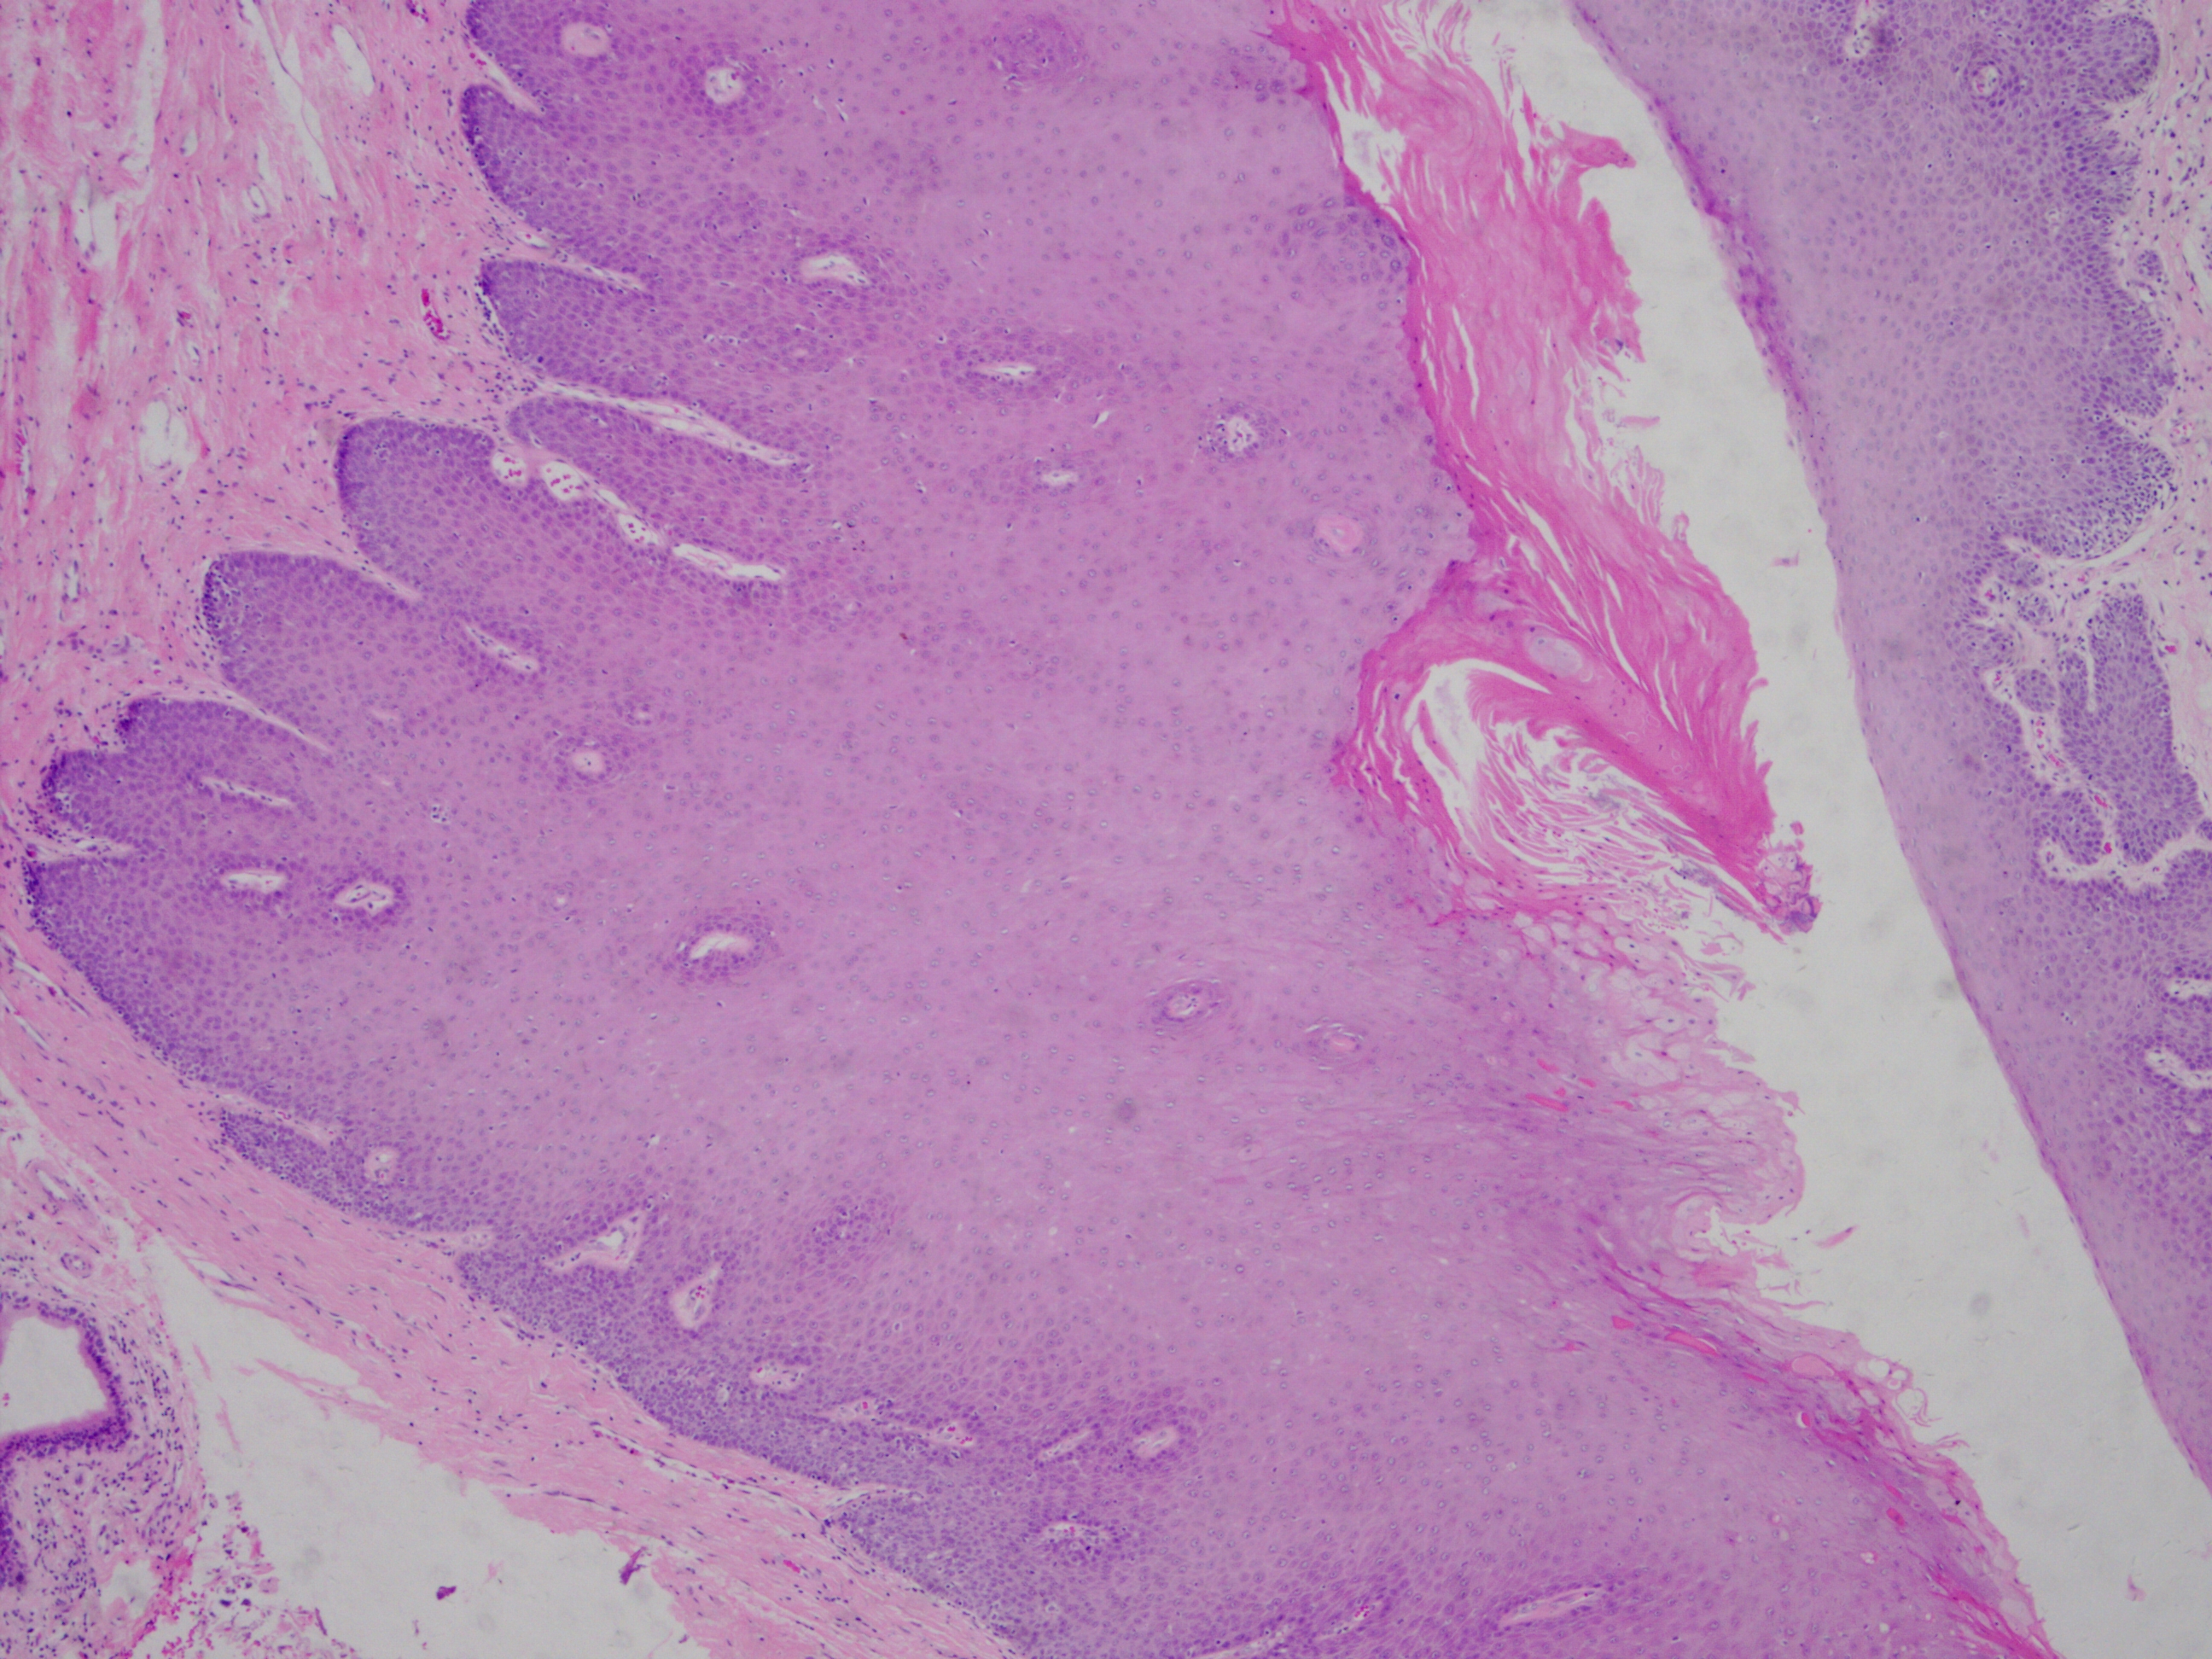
(H&E, ×40)
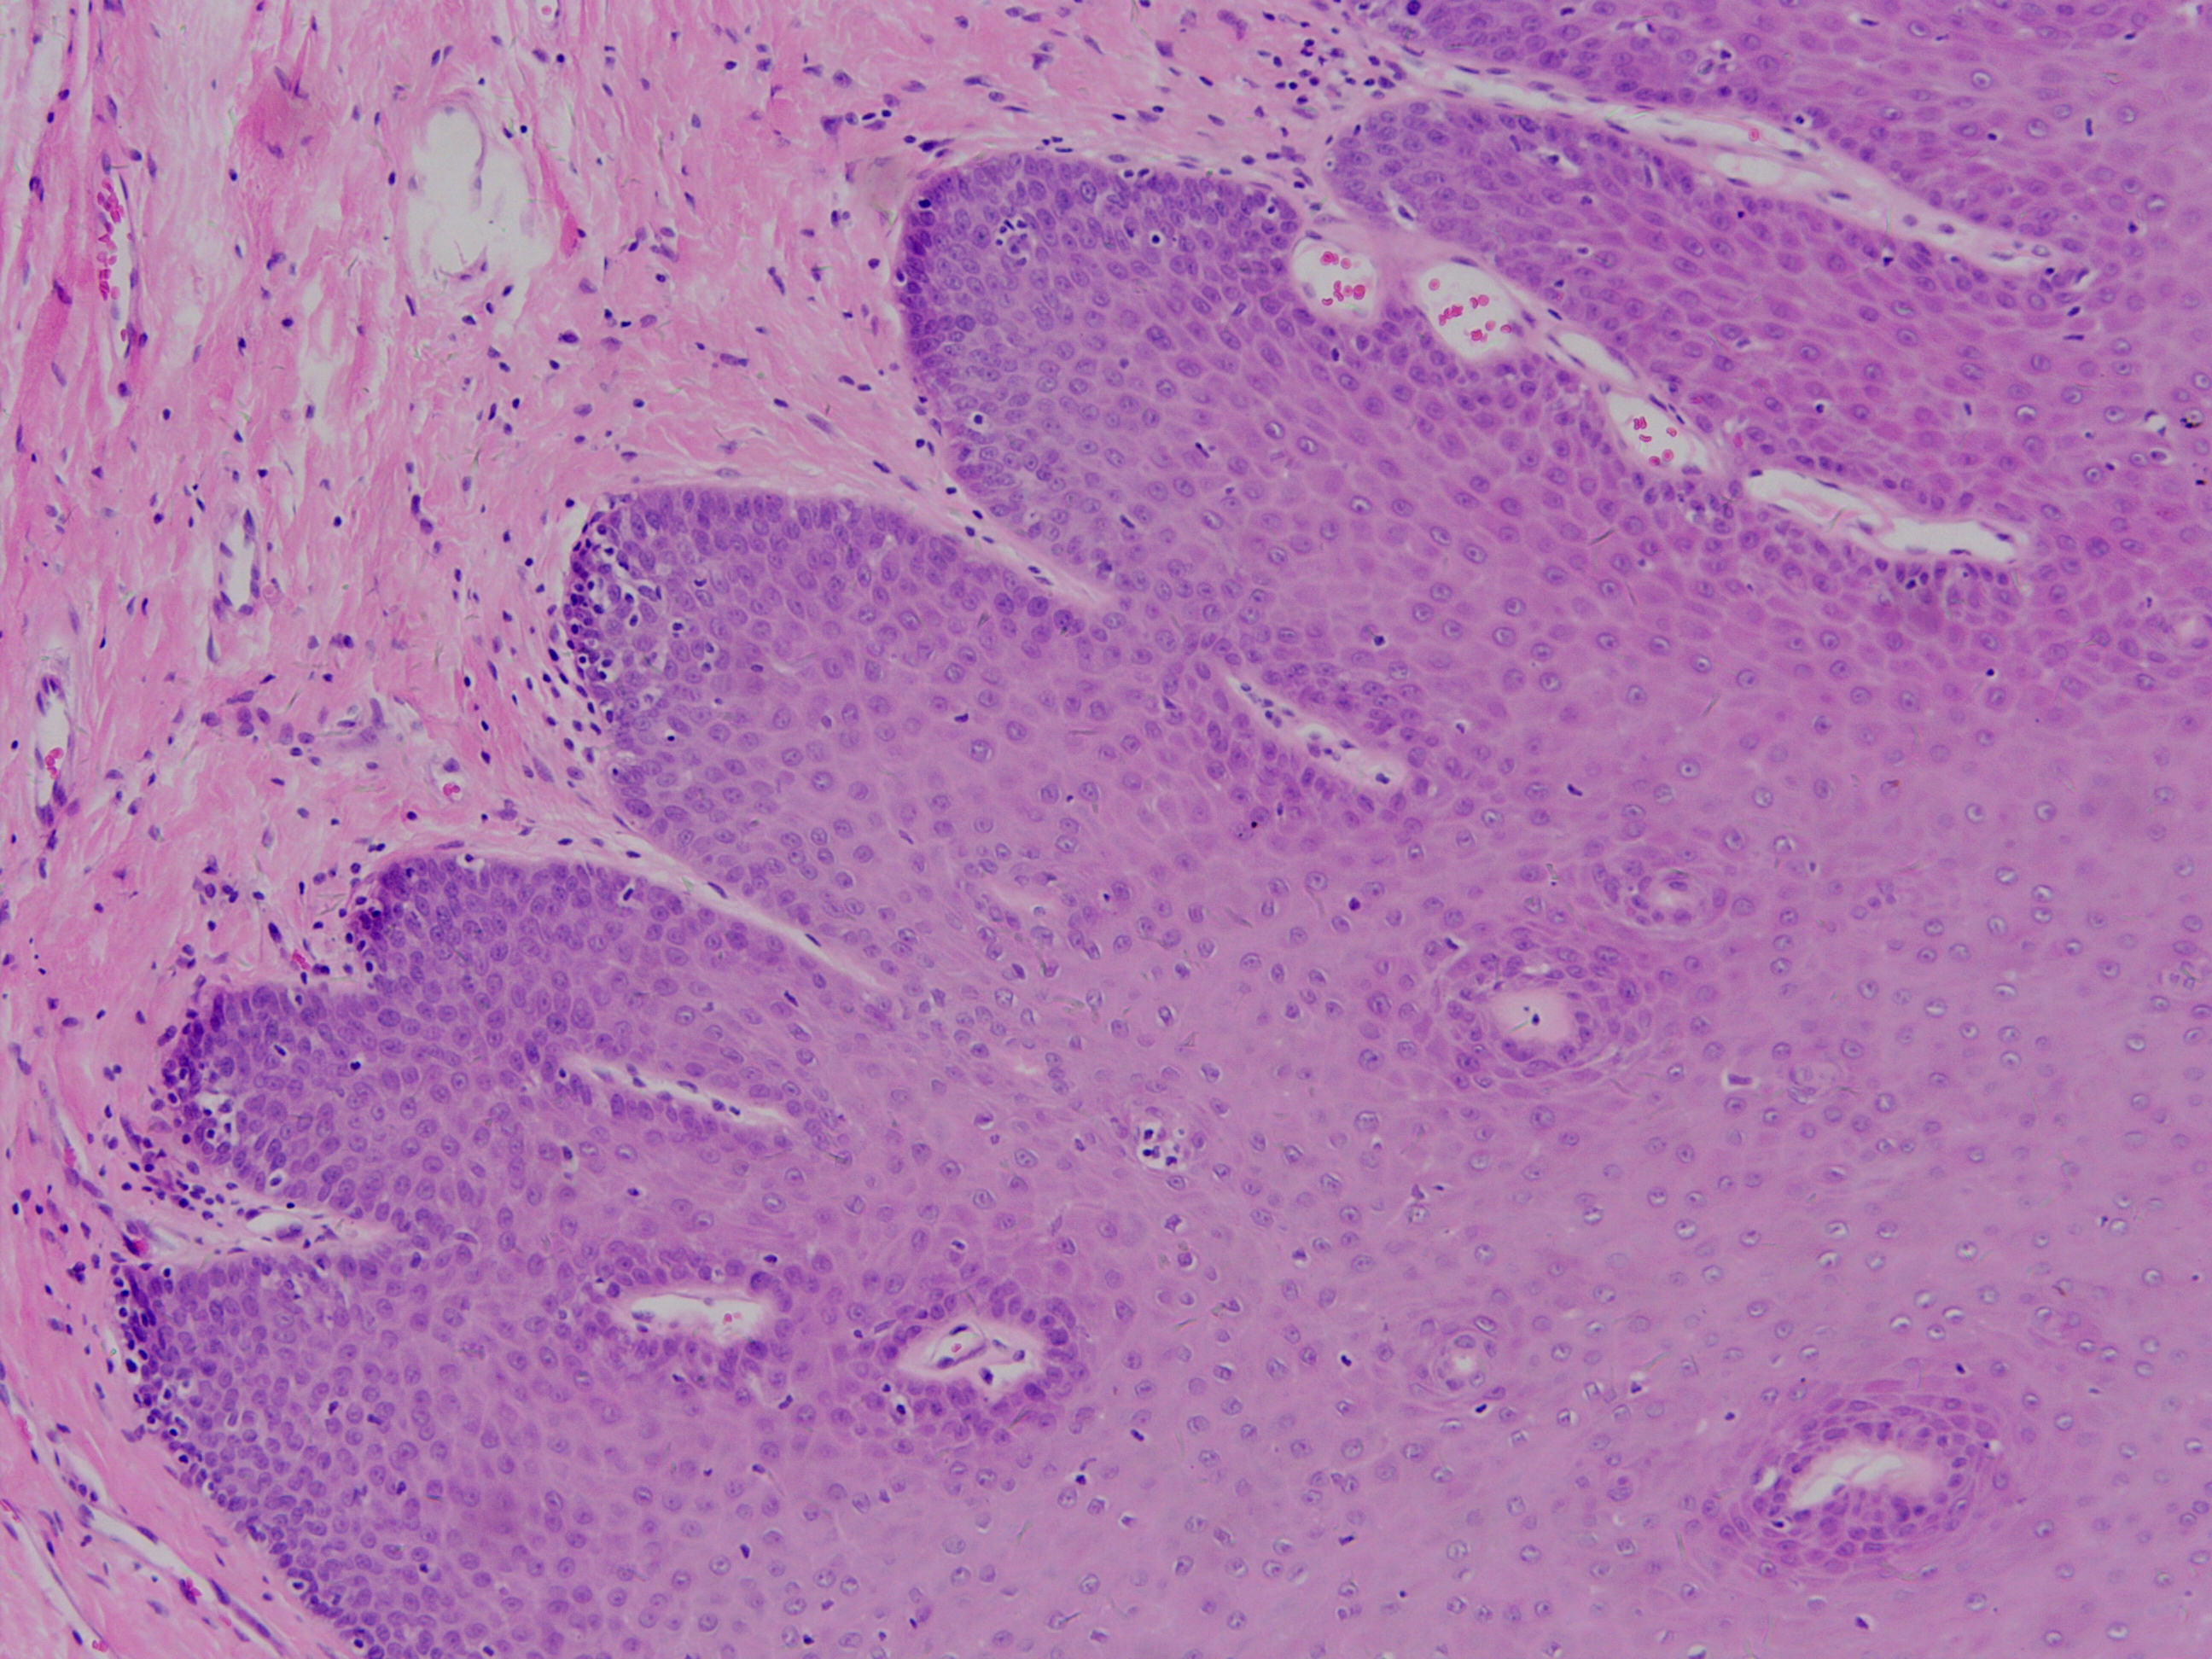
(H&E, ×100)
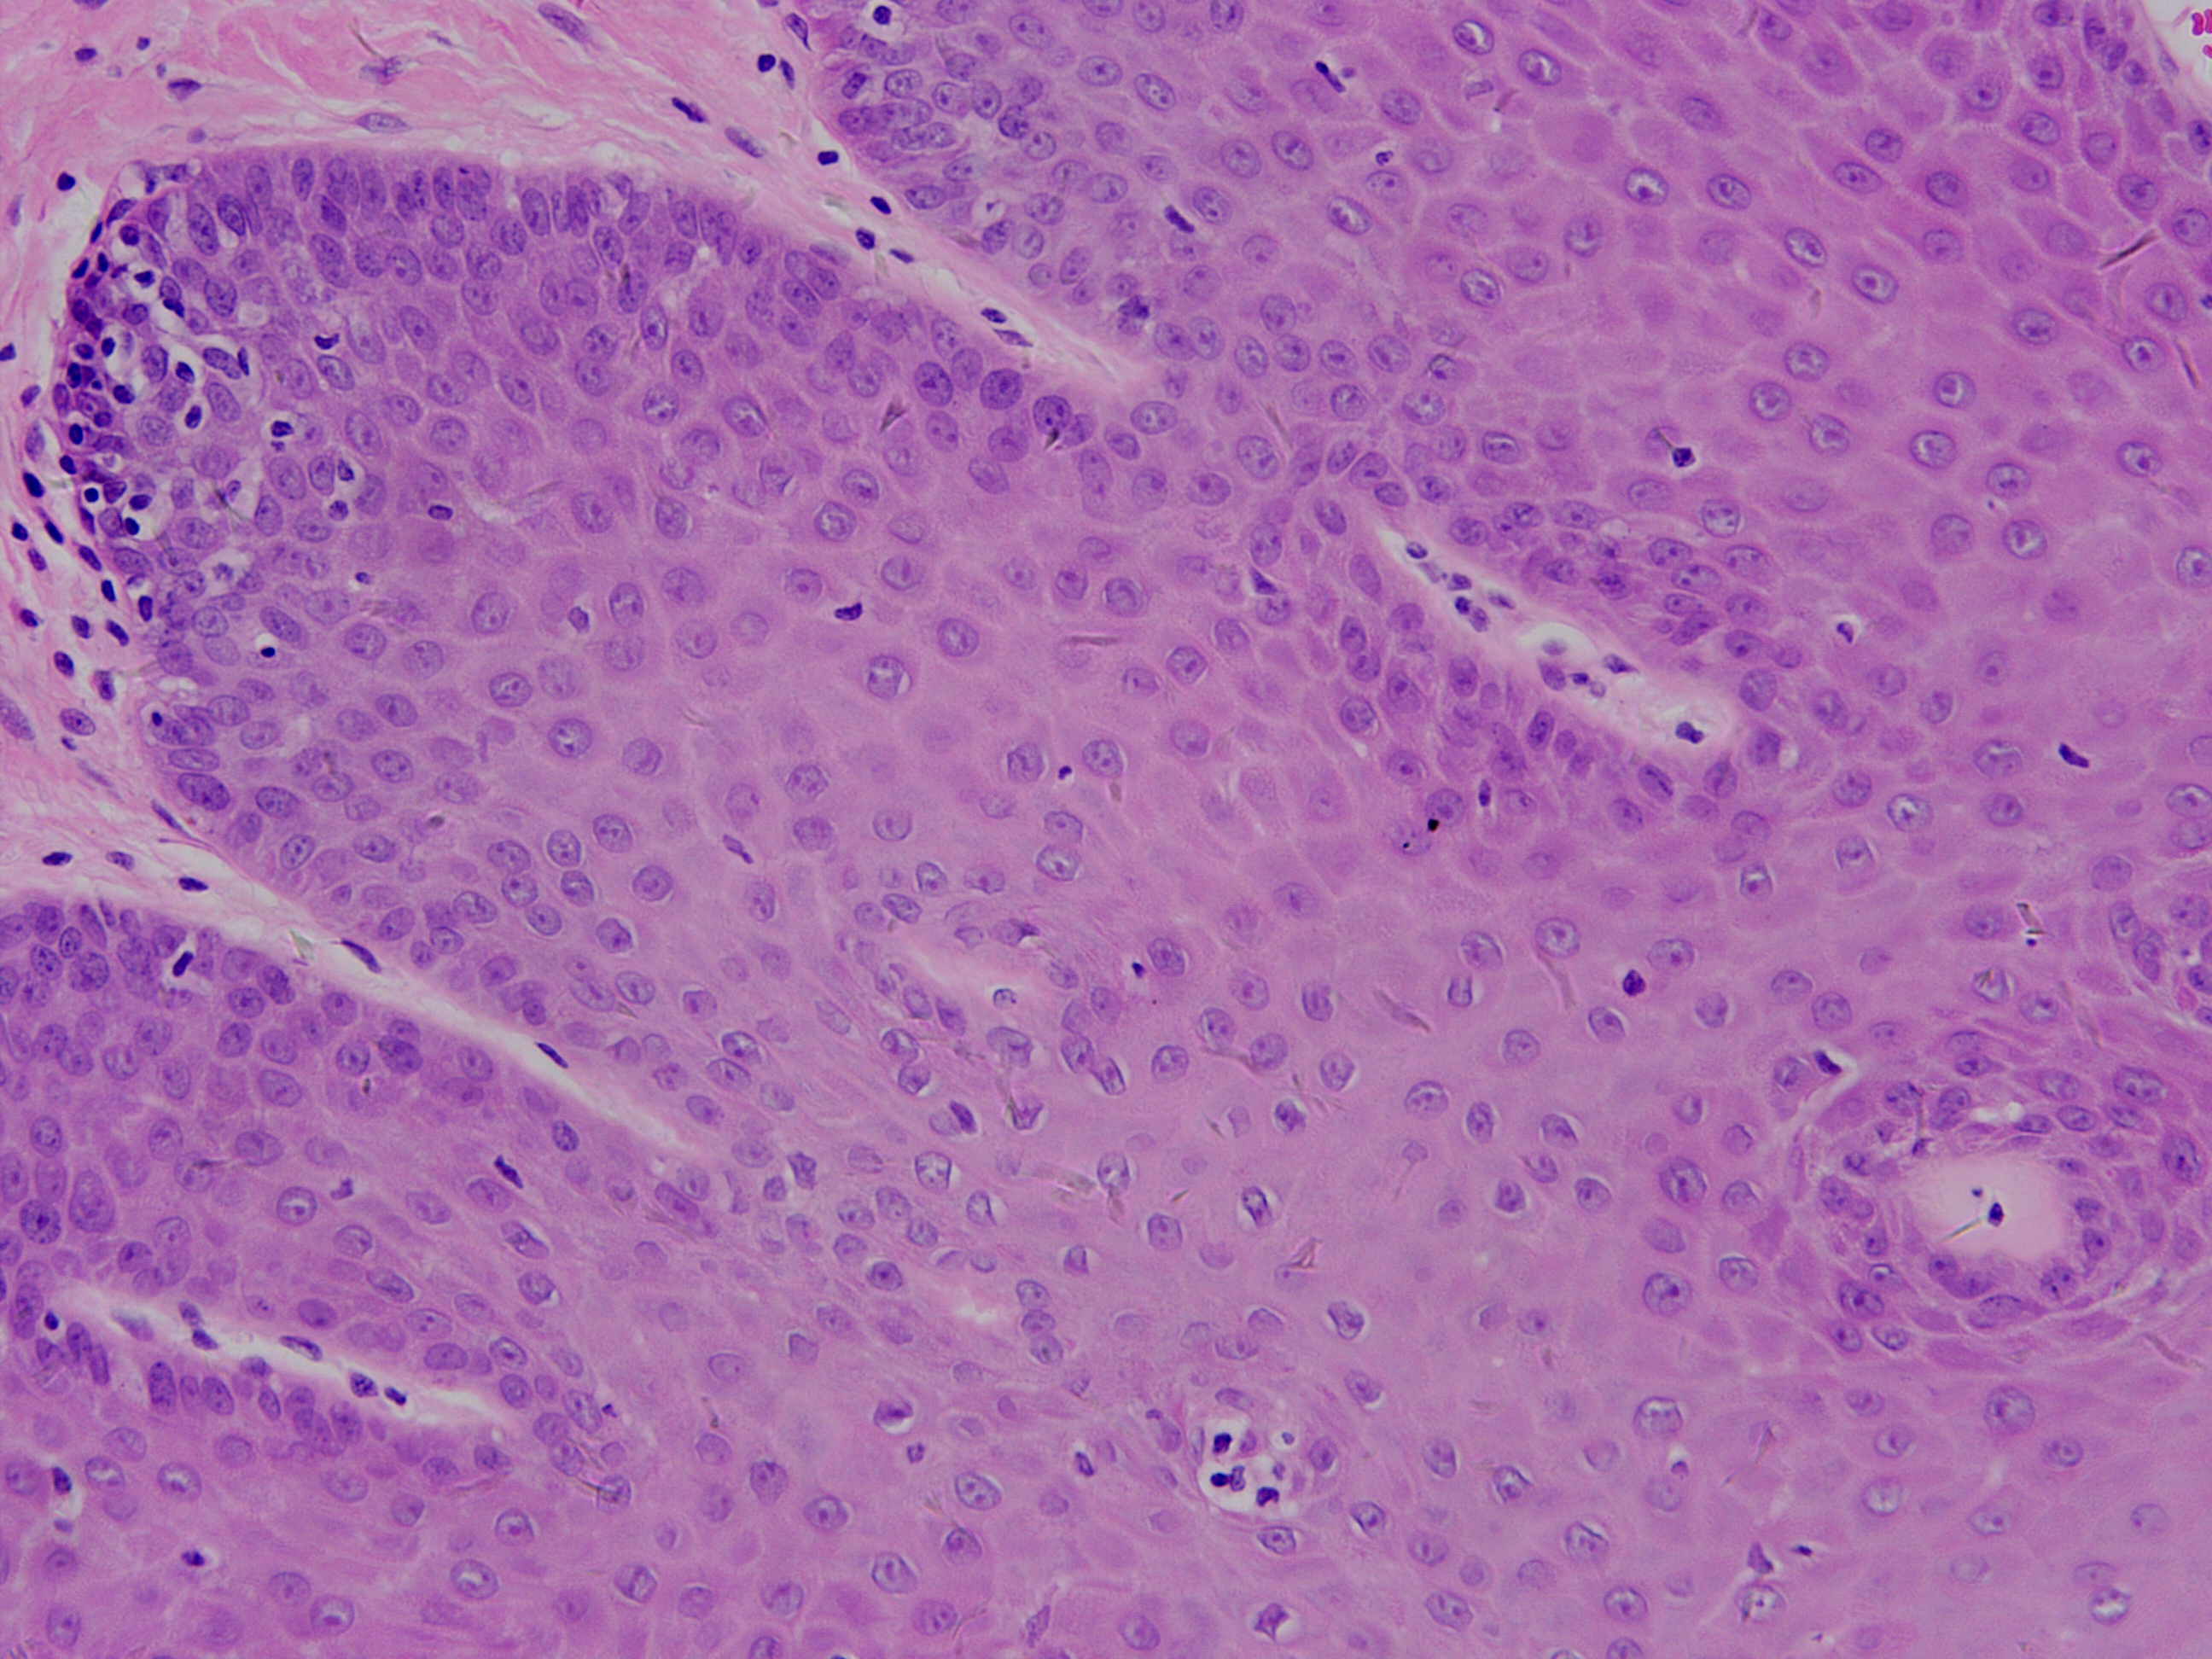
(H&E, ×200)
Hematoxylin and eosin section from the gingiva or jaw, with the lesion photographed through the microscope.
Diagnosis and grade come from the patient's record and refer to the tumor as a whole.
Diagnosis: squamous cell carcinoma
Differentiation: moderately differentiated